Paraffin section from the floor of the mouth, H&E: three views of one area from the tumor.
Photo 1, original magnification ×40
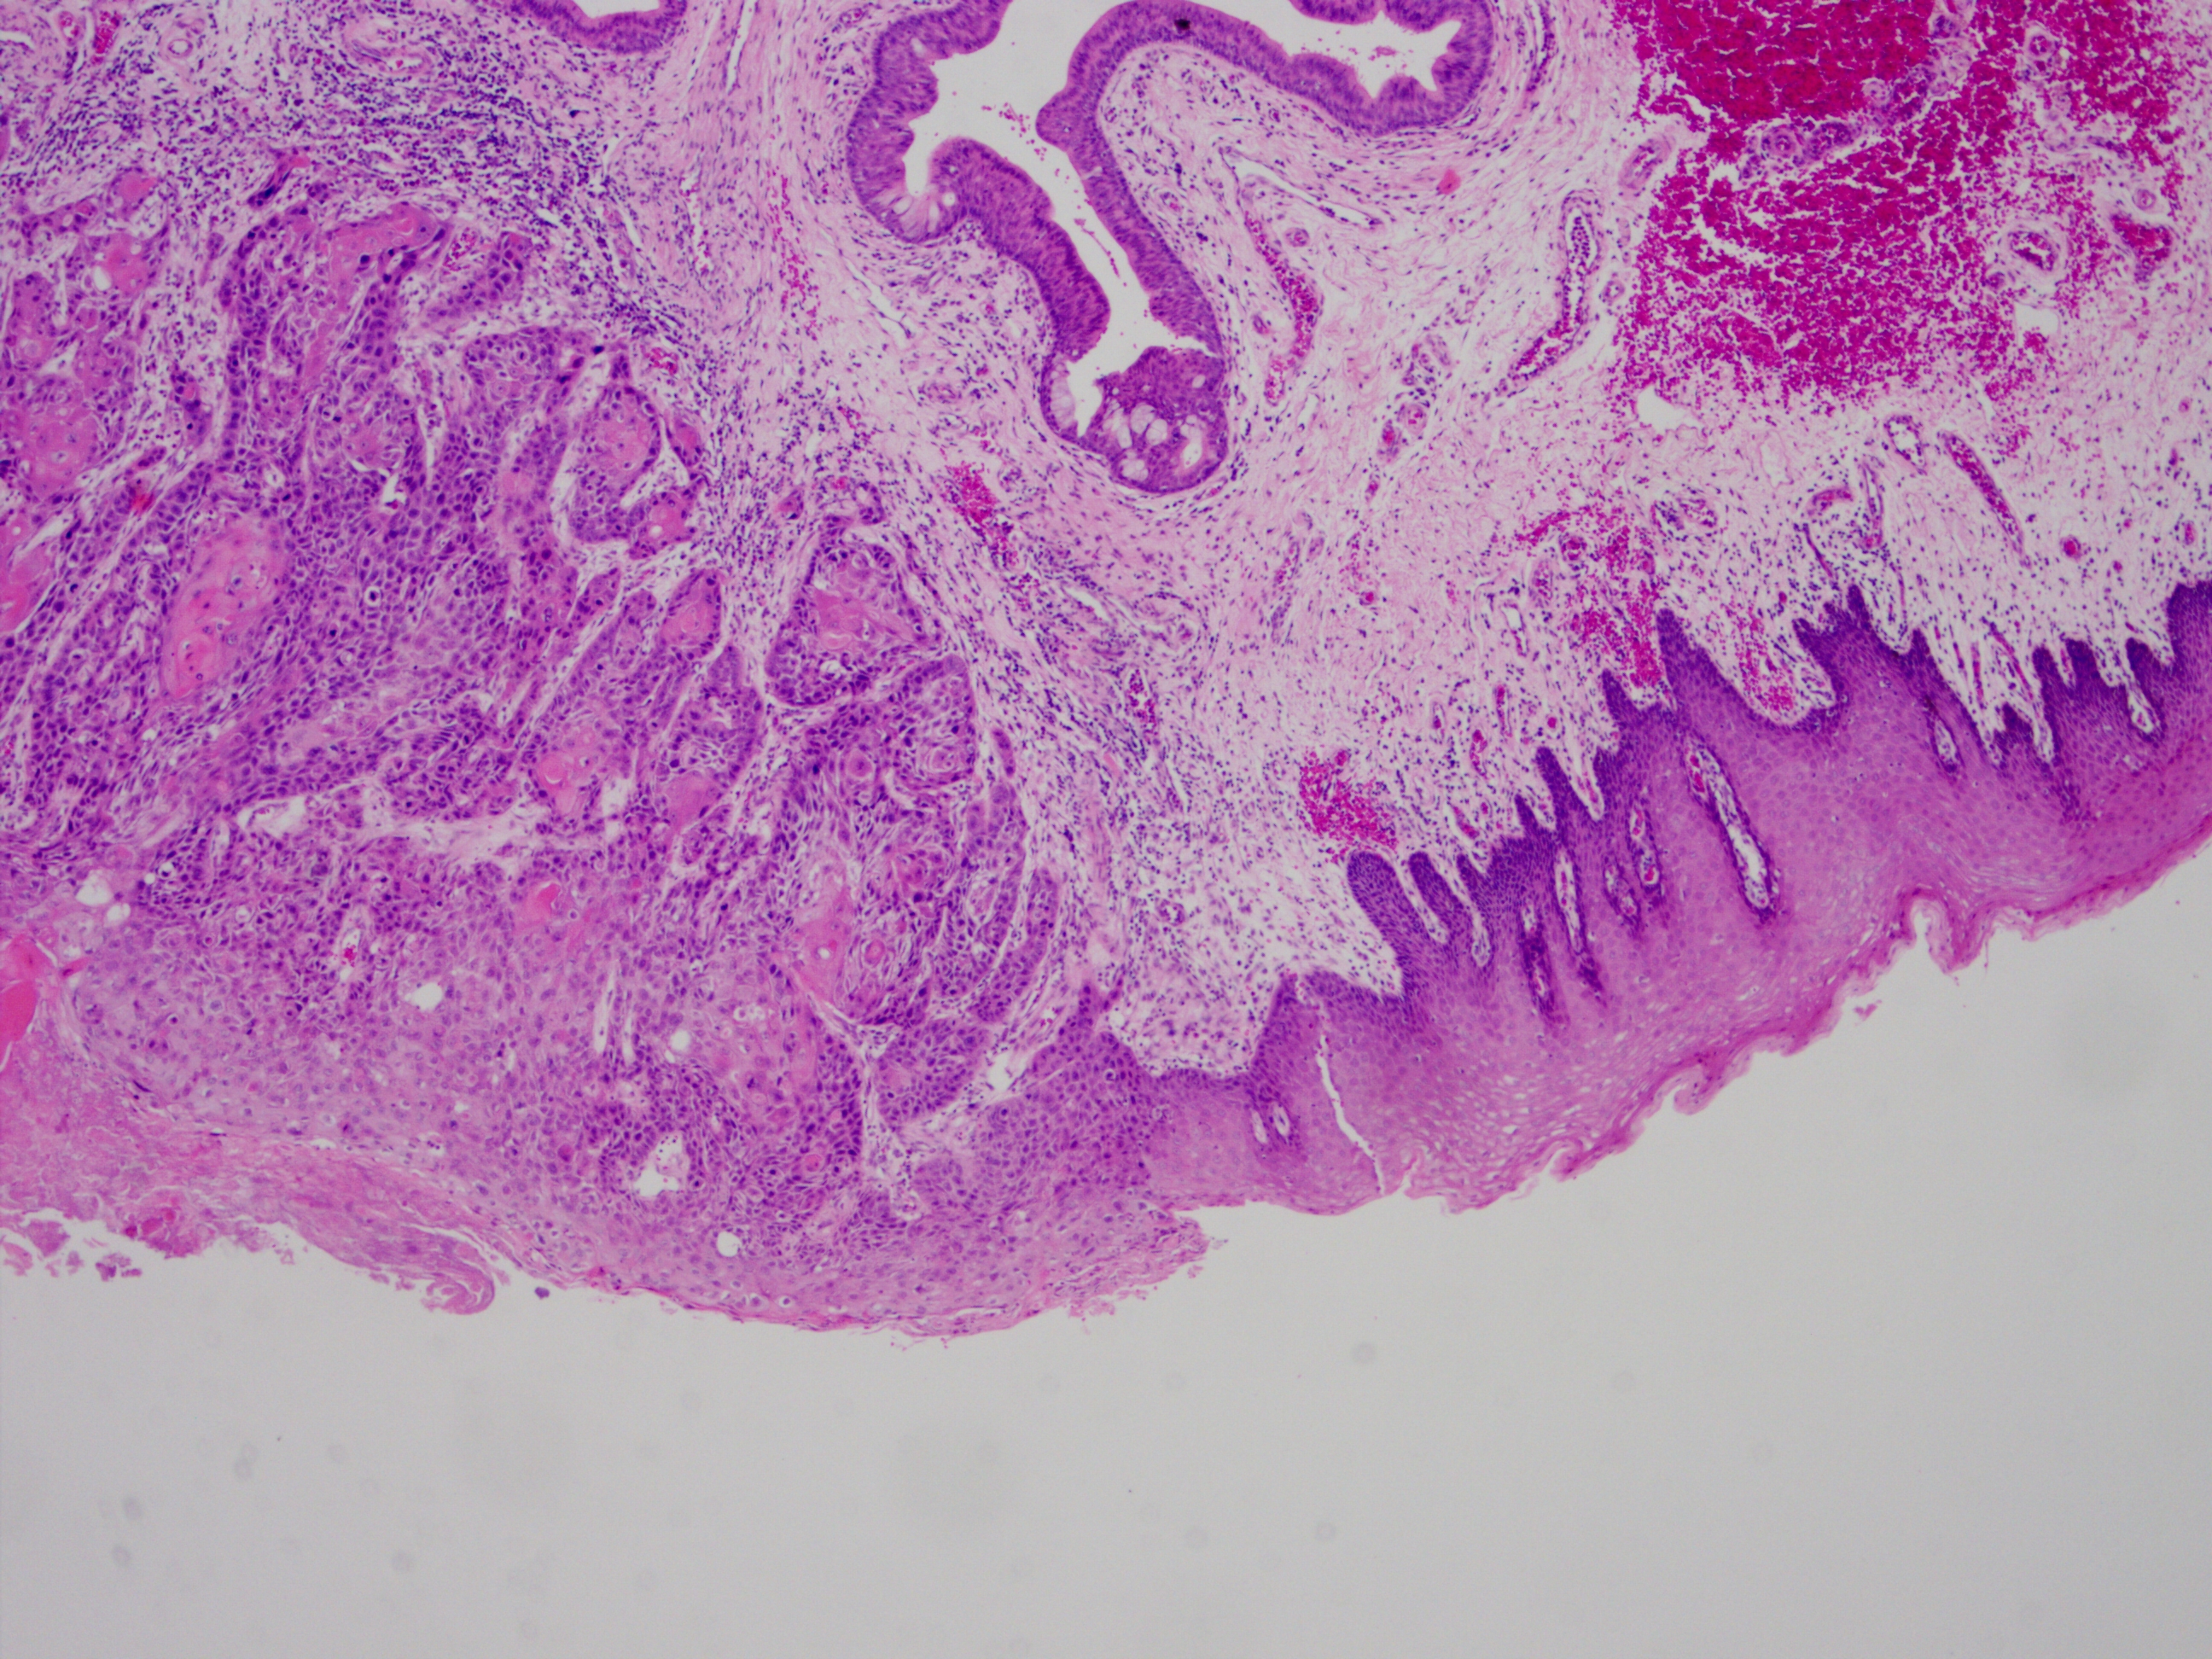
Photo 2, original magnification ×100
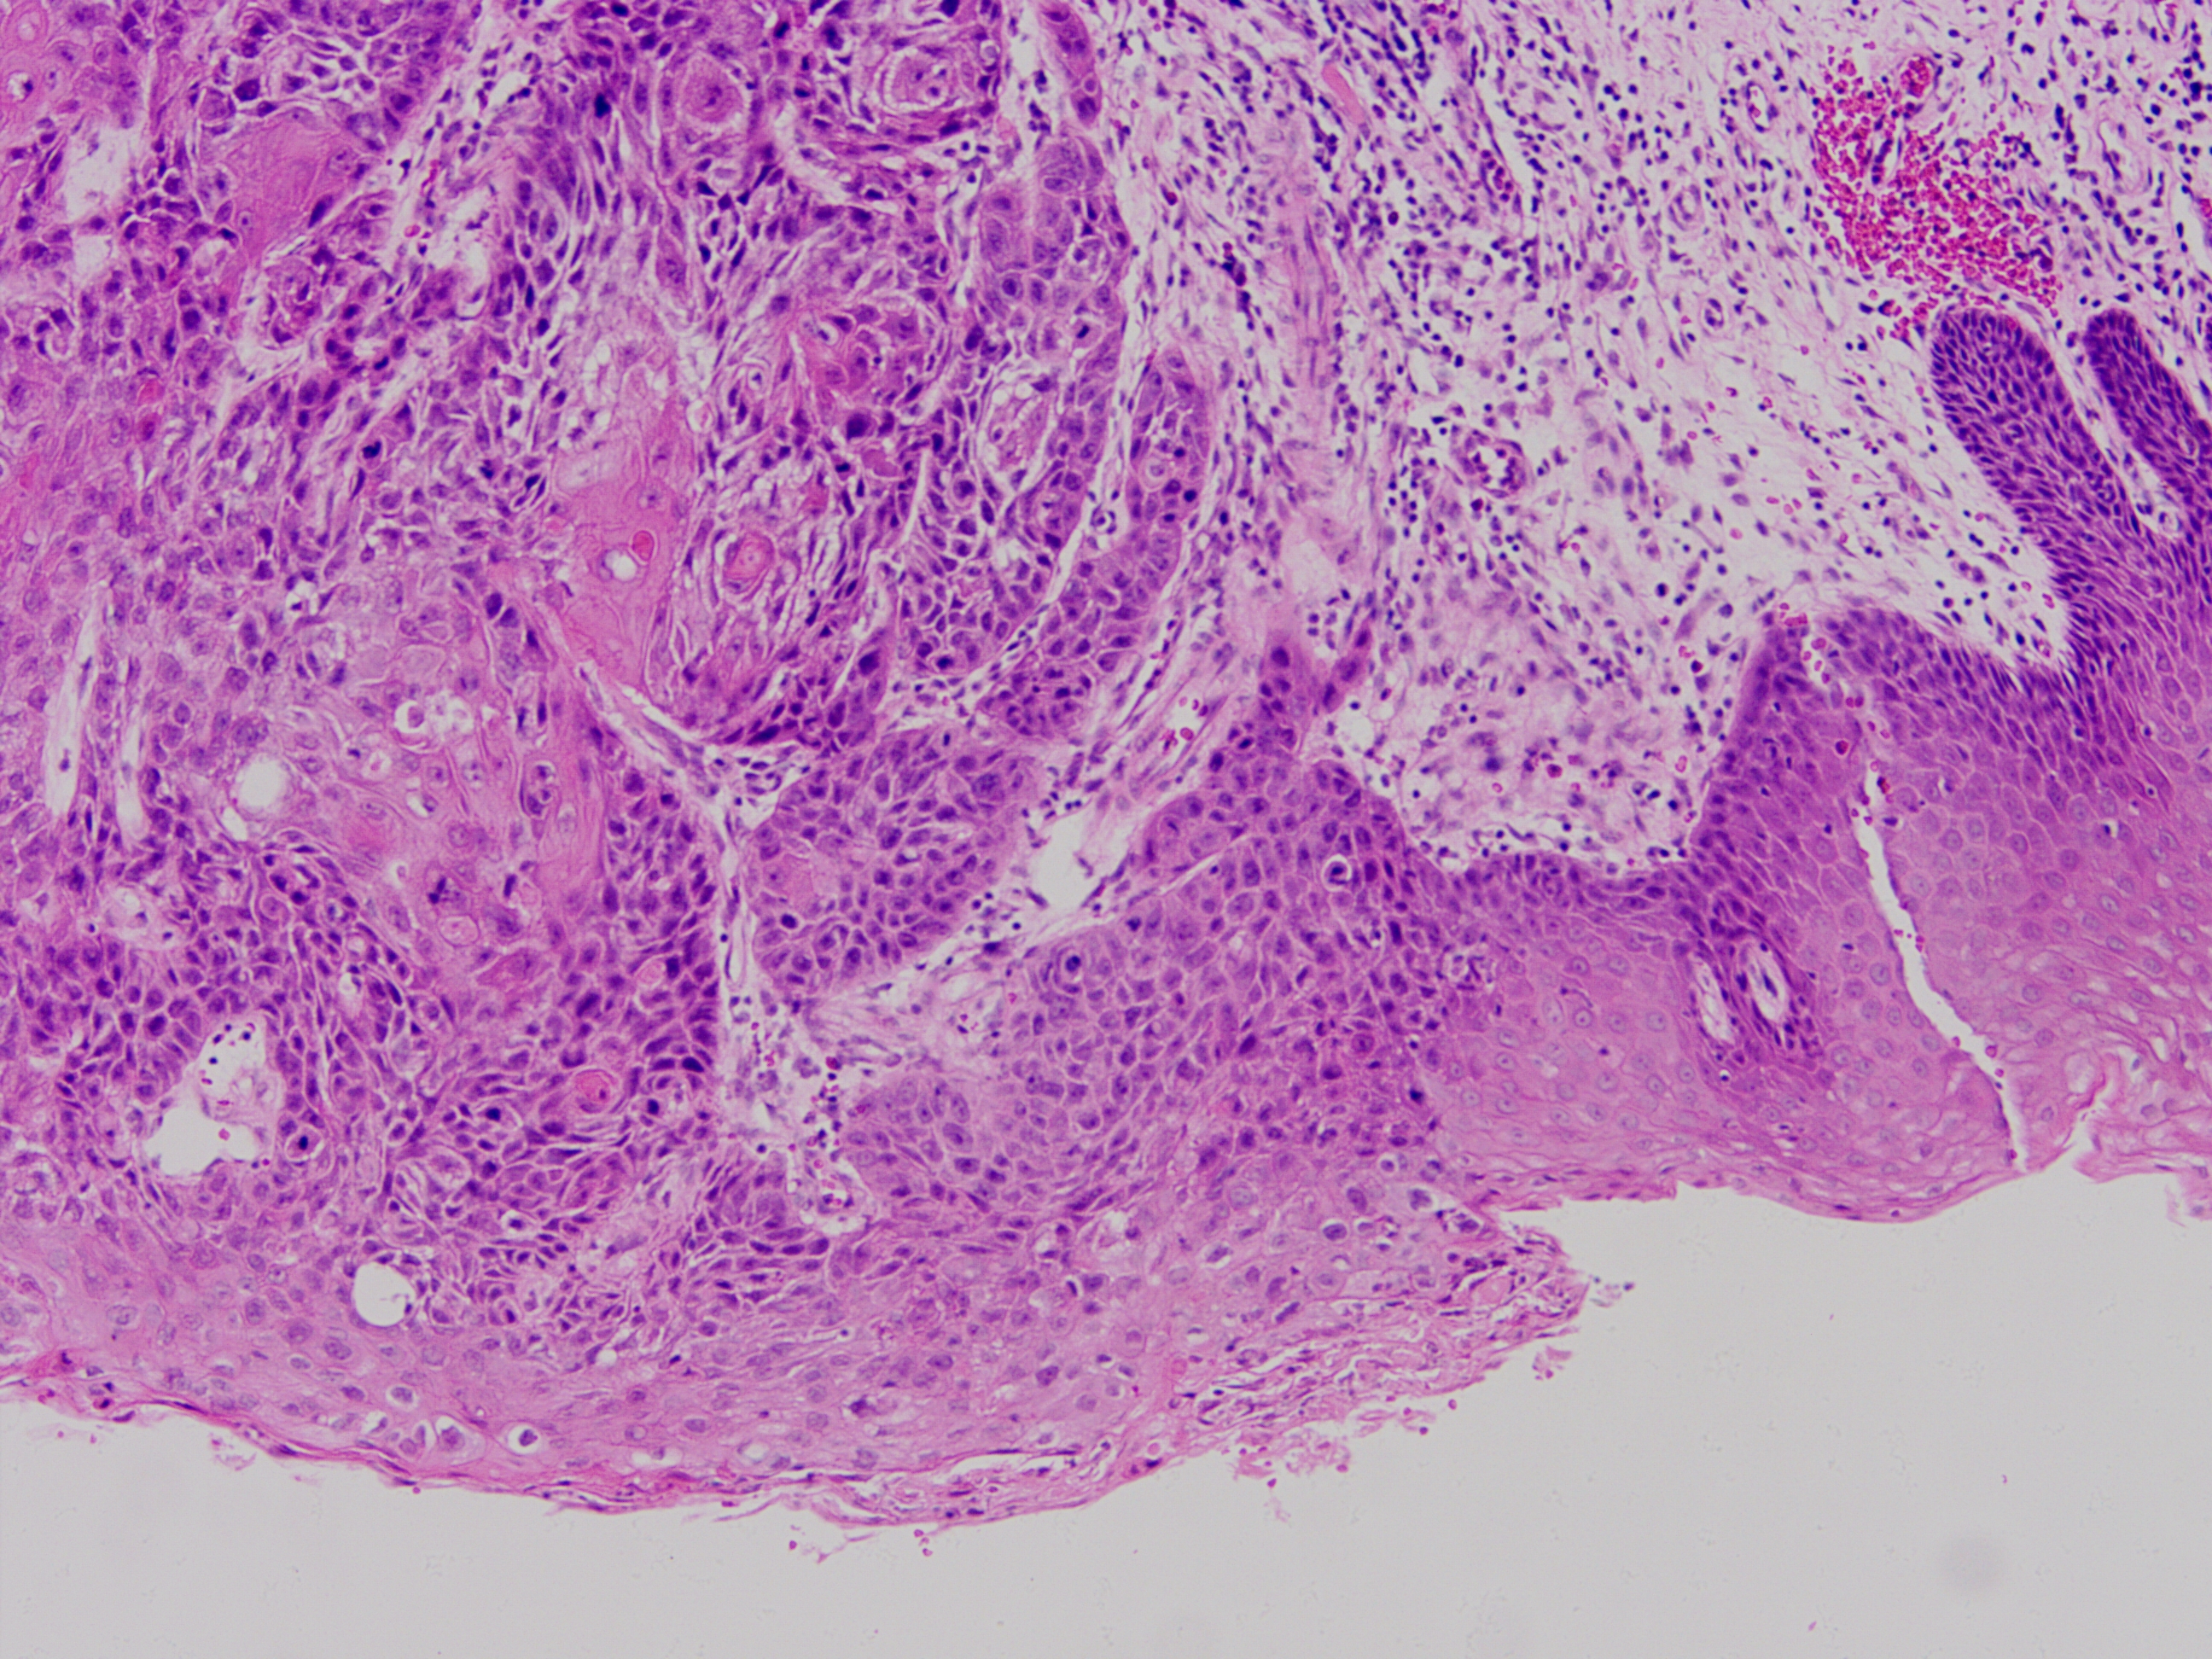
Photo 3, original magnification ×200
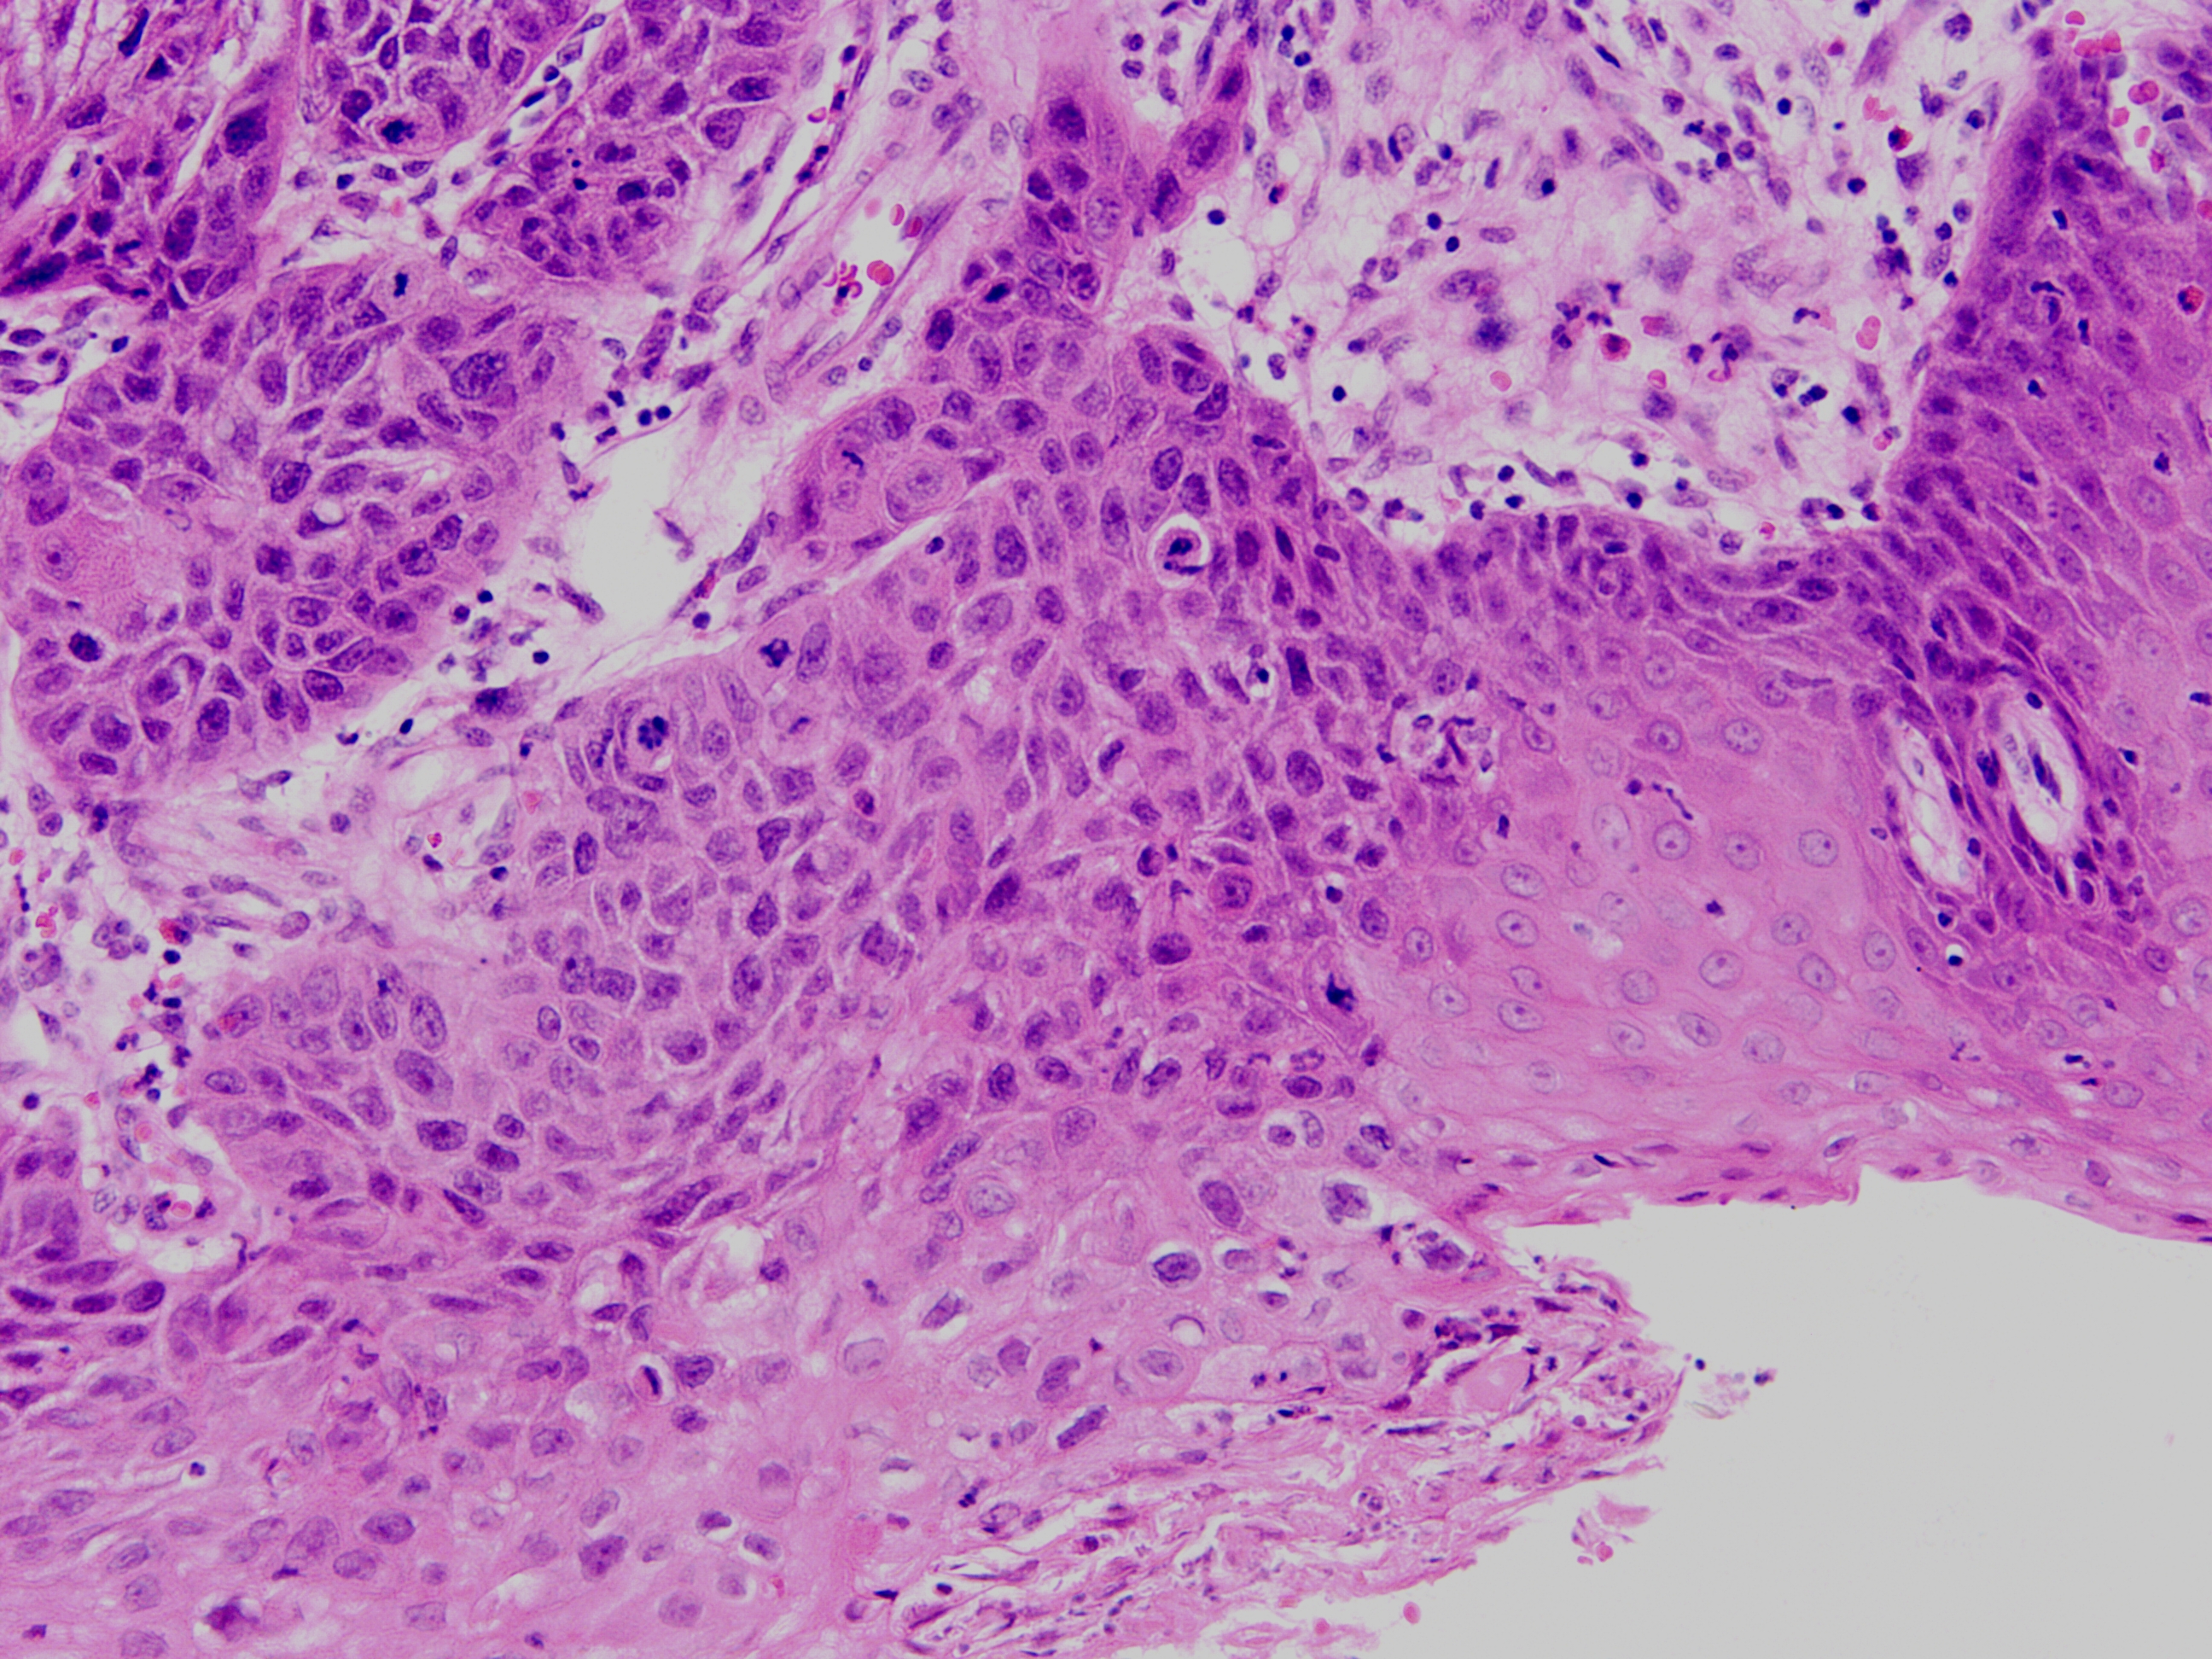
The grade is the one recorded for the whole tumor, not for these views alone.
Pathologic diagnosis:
Oral squamous cell carcinoma, well differentiated.